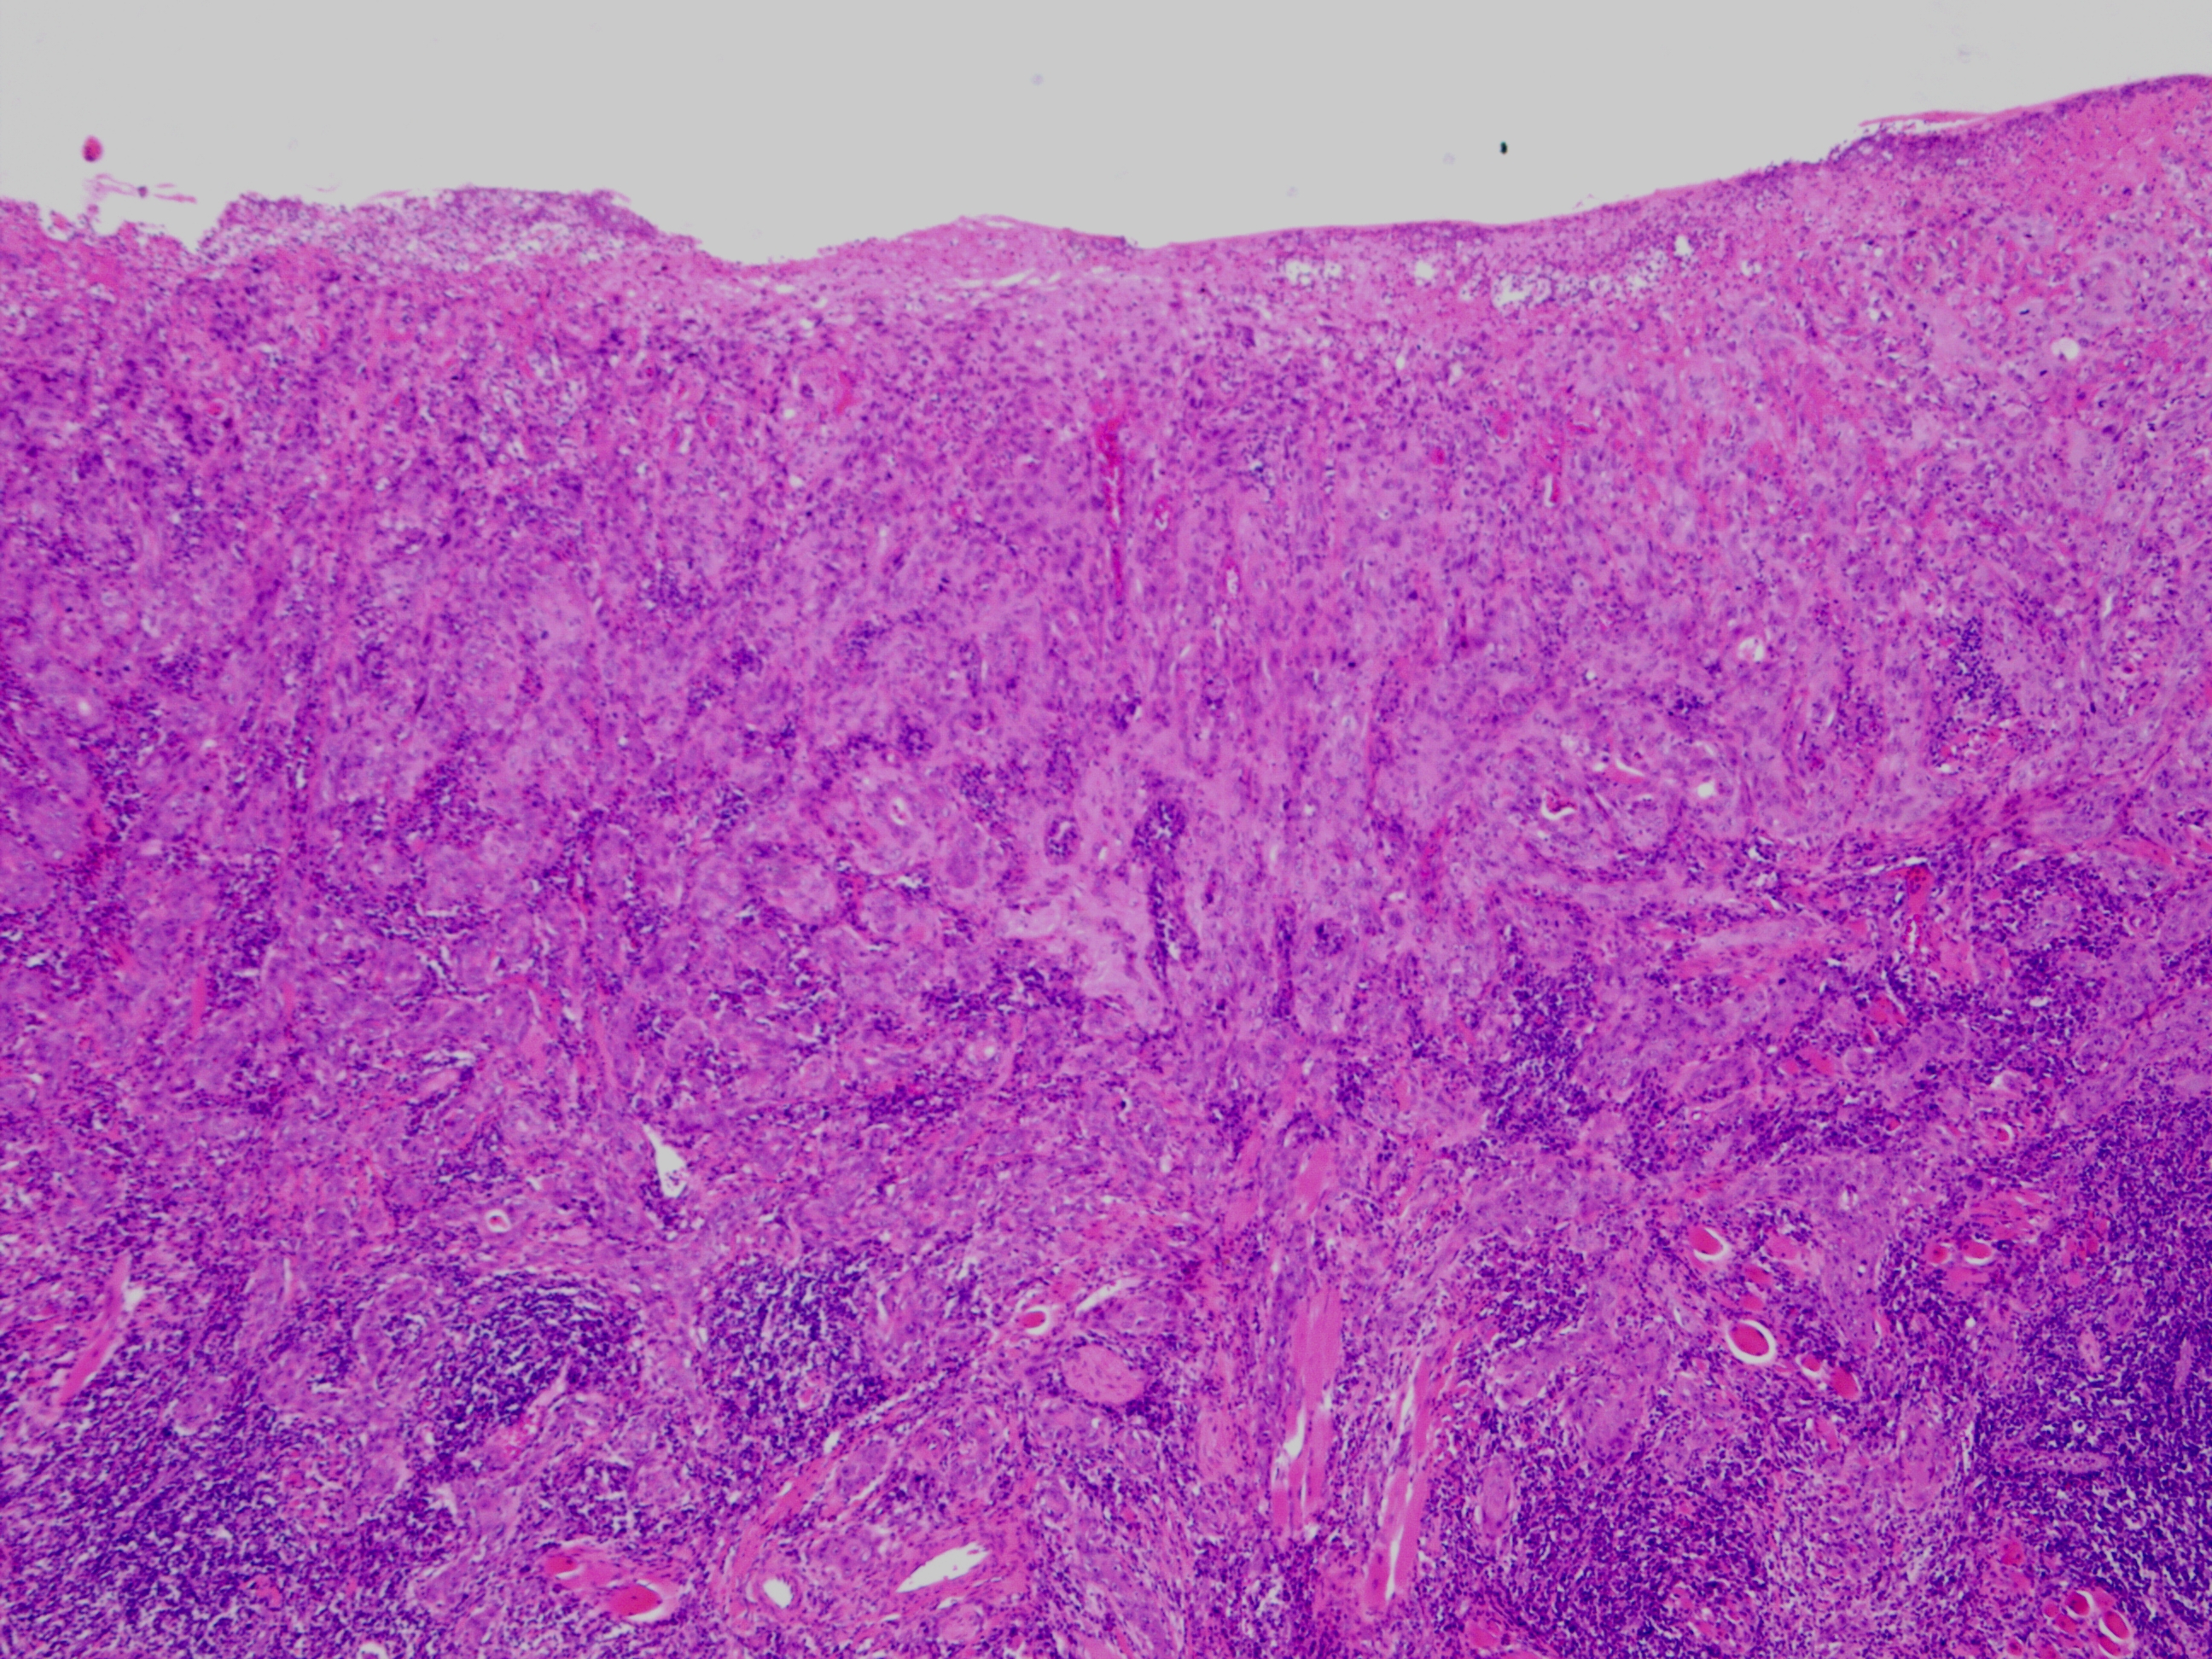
View 1: ×40.
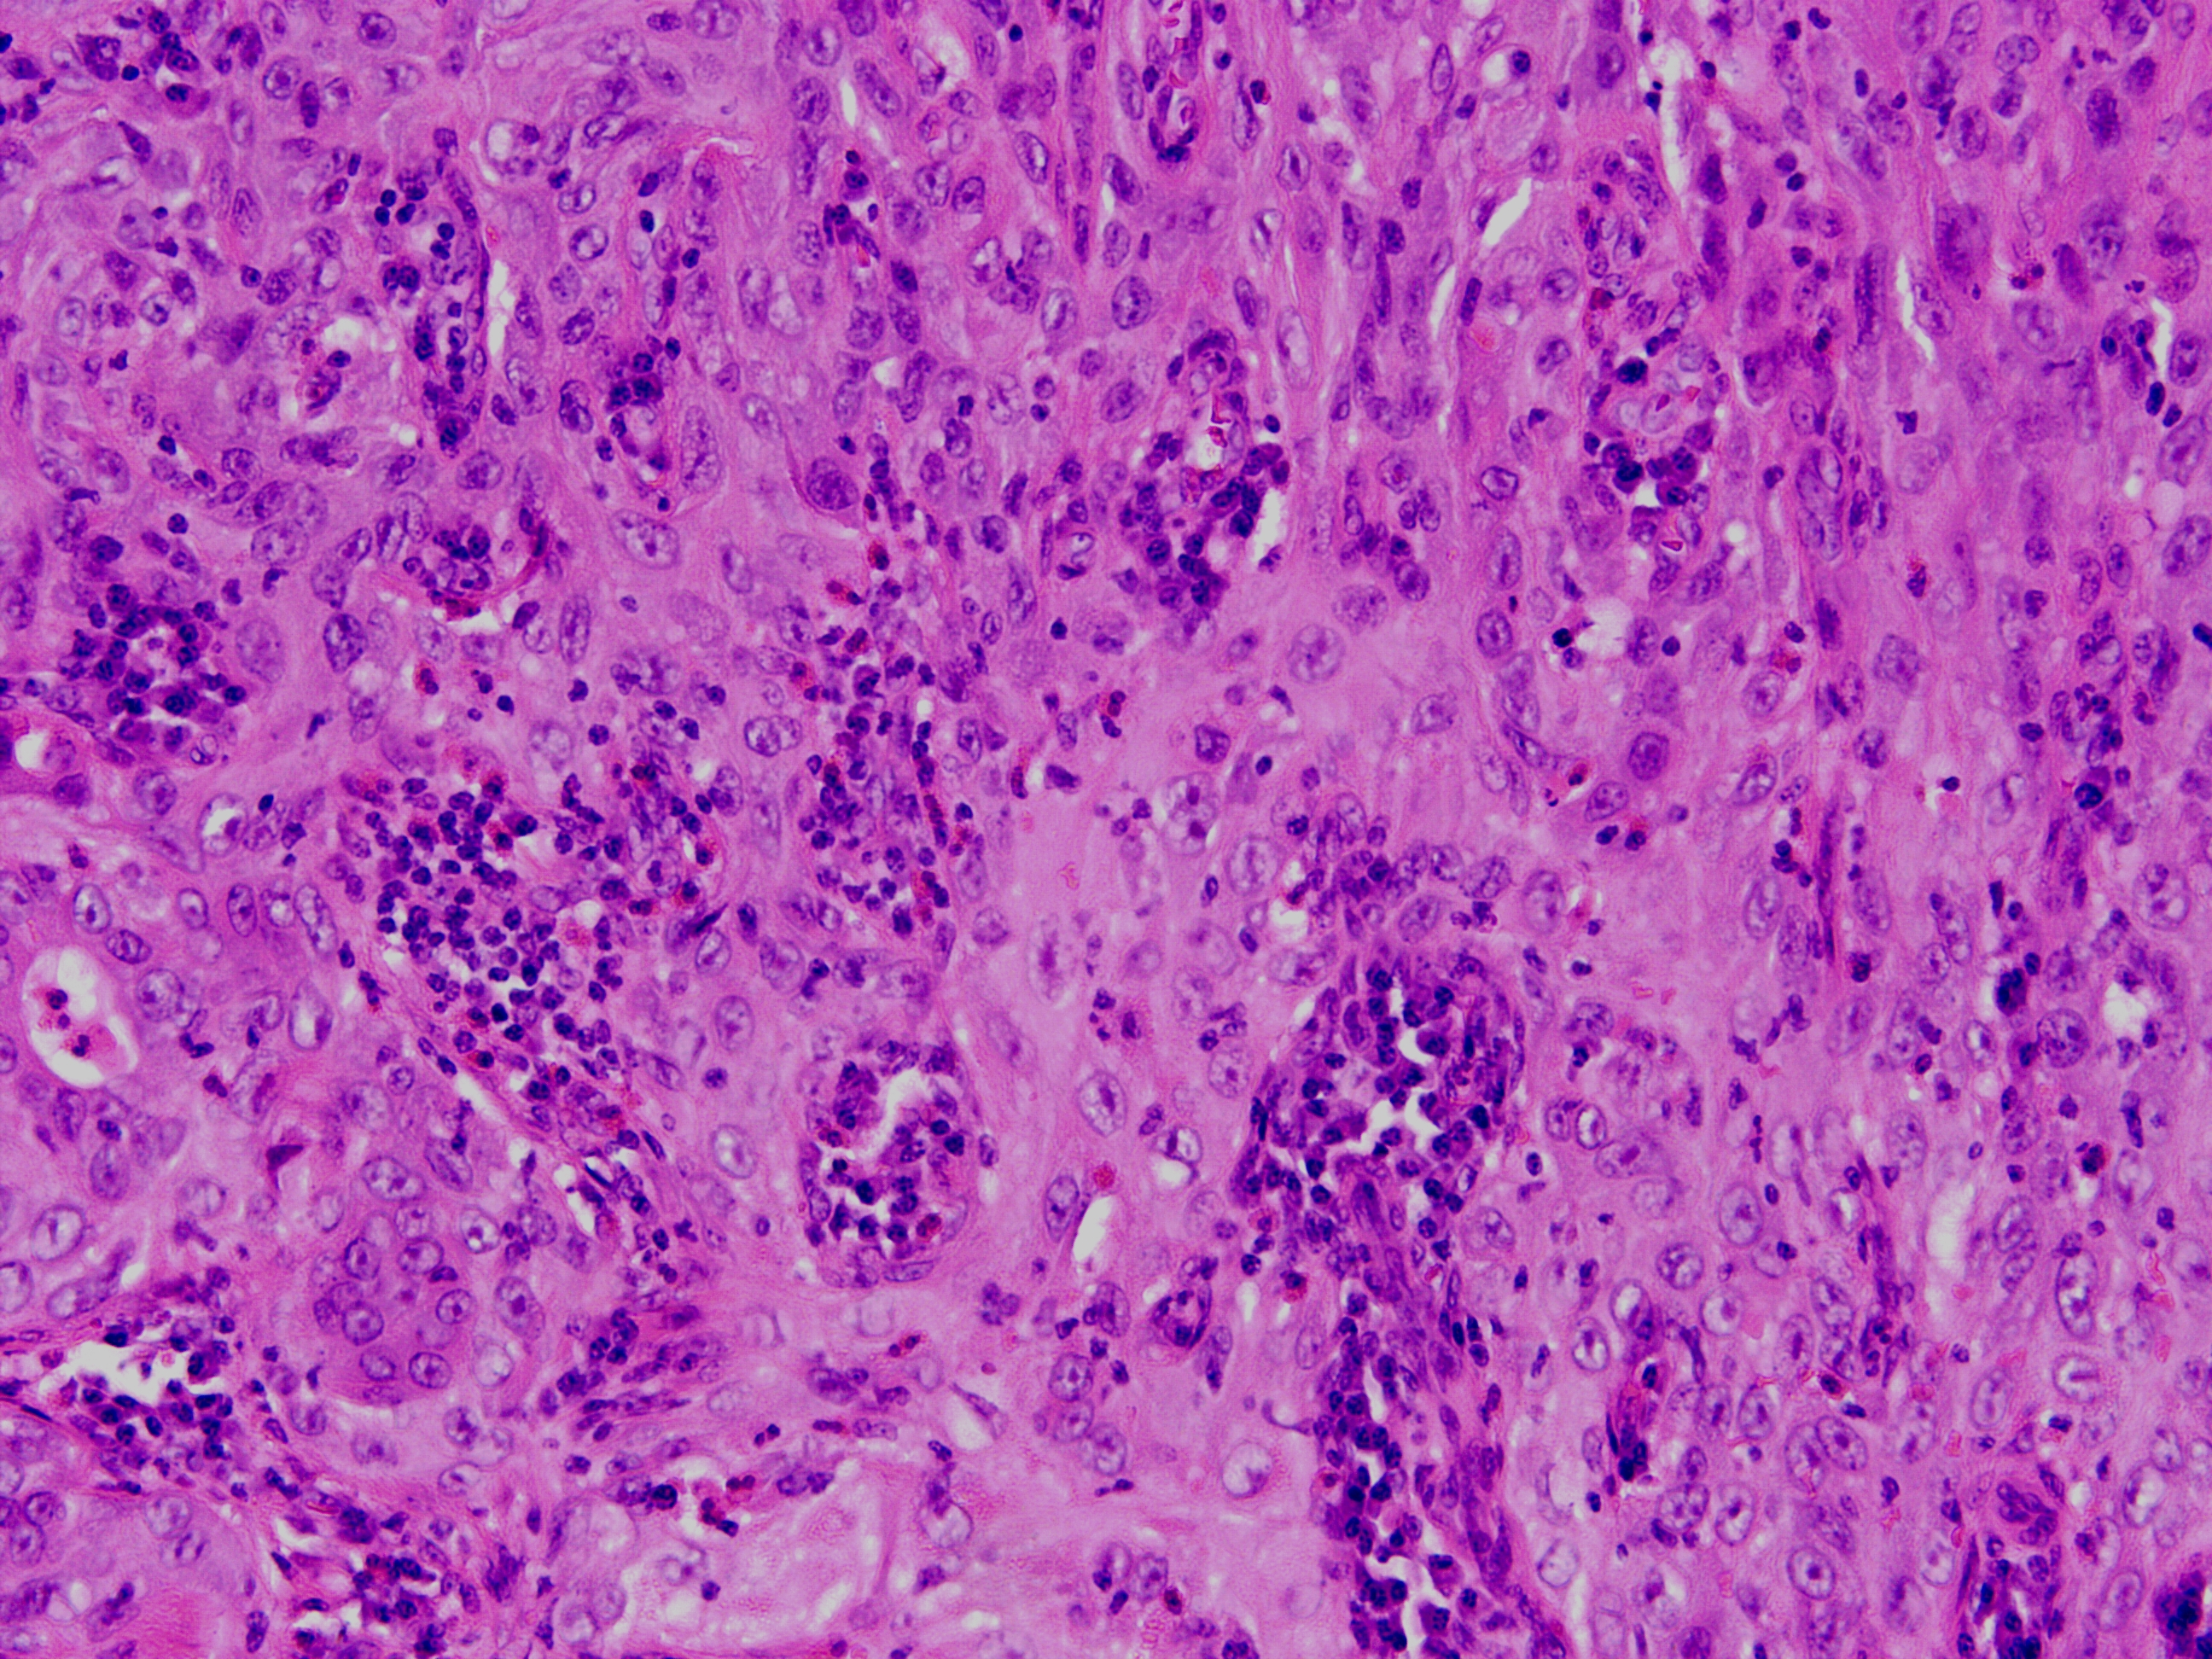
View 2: ×200.
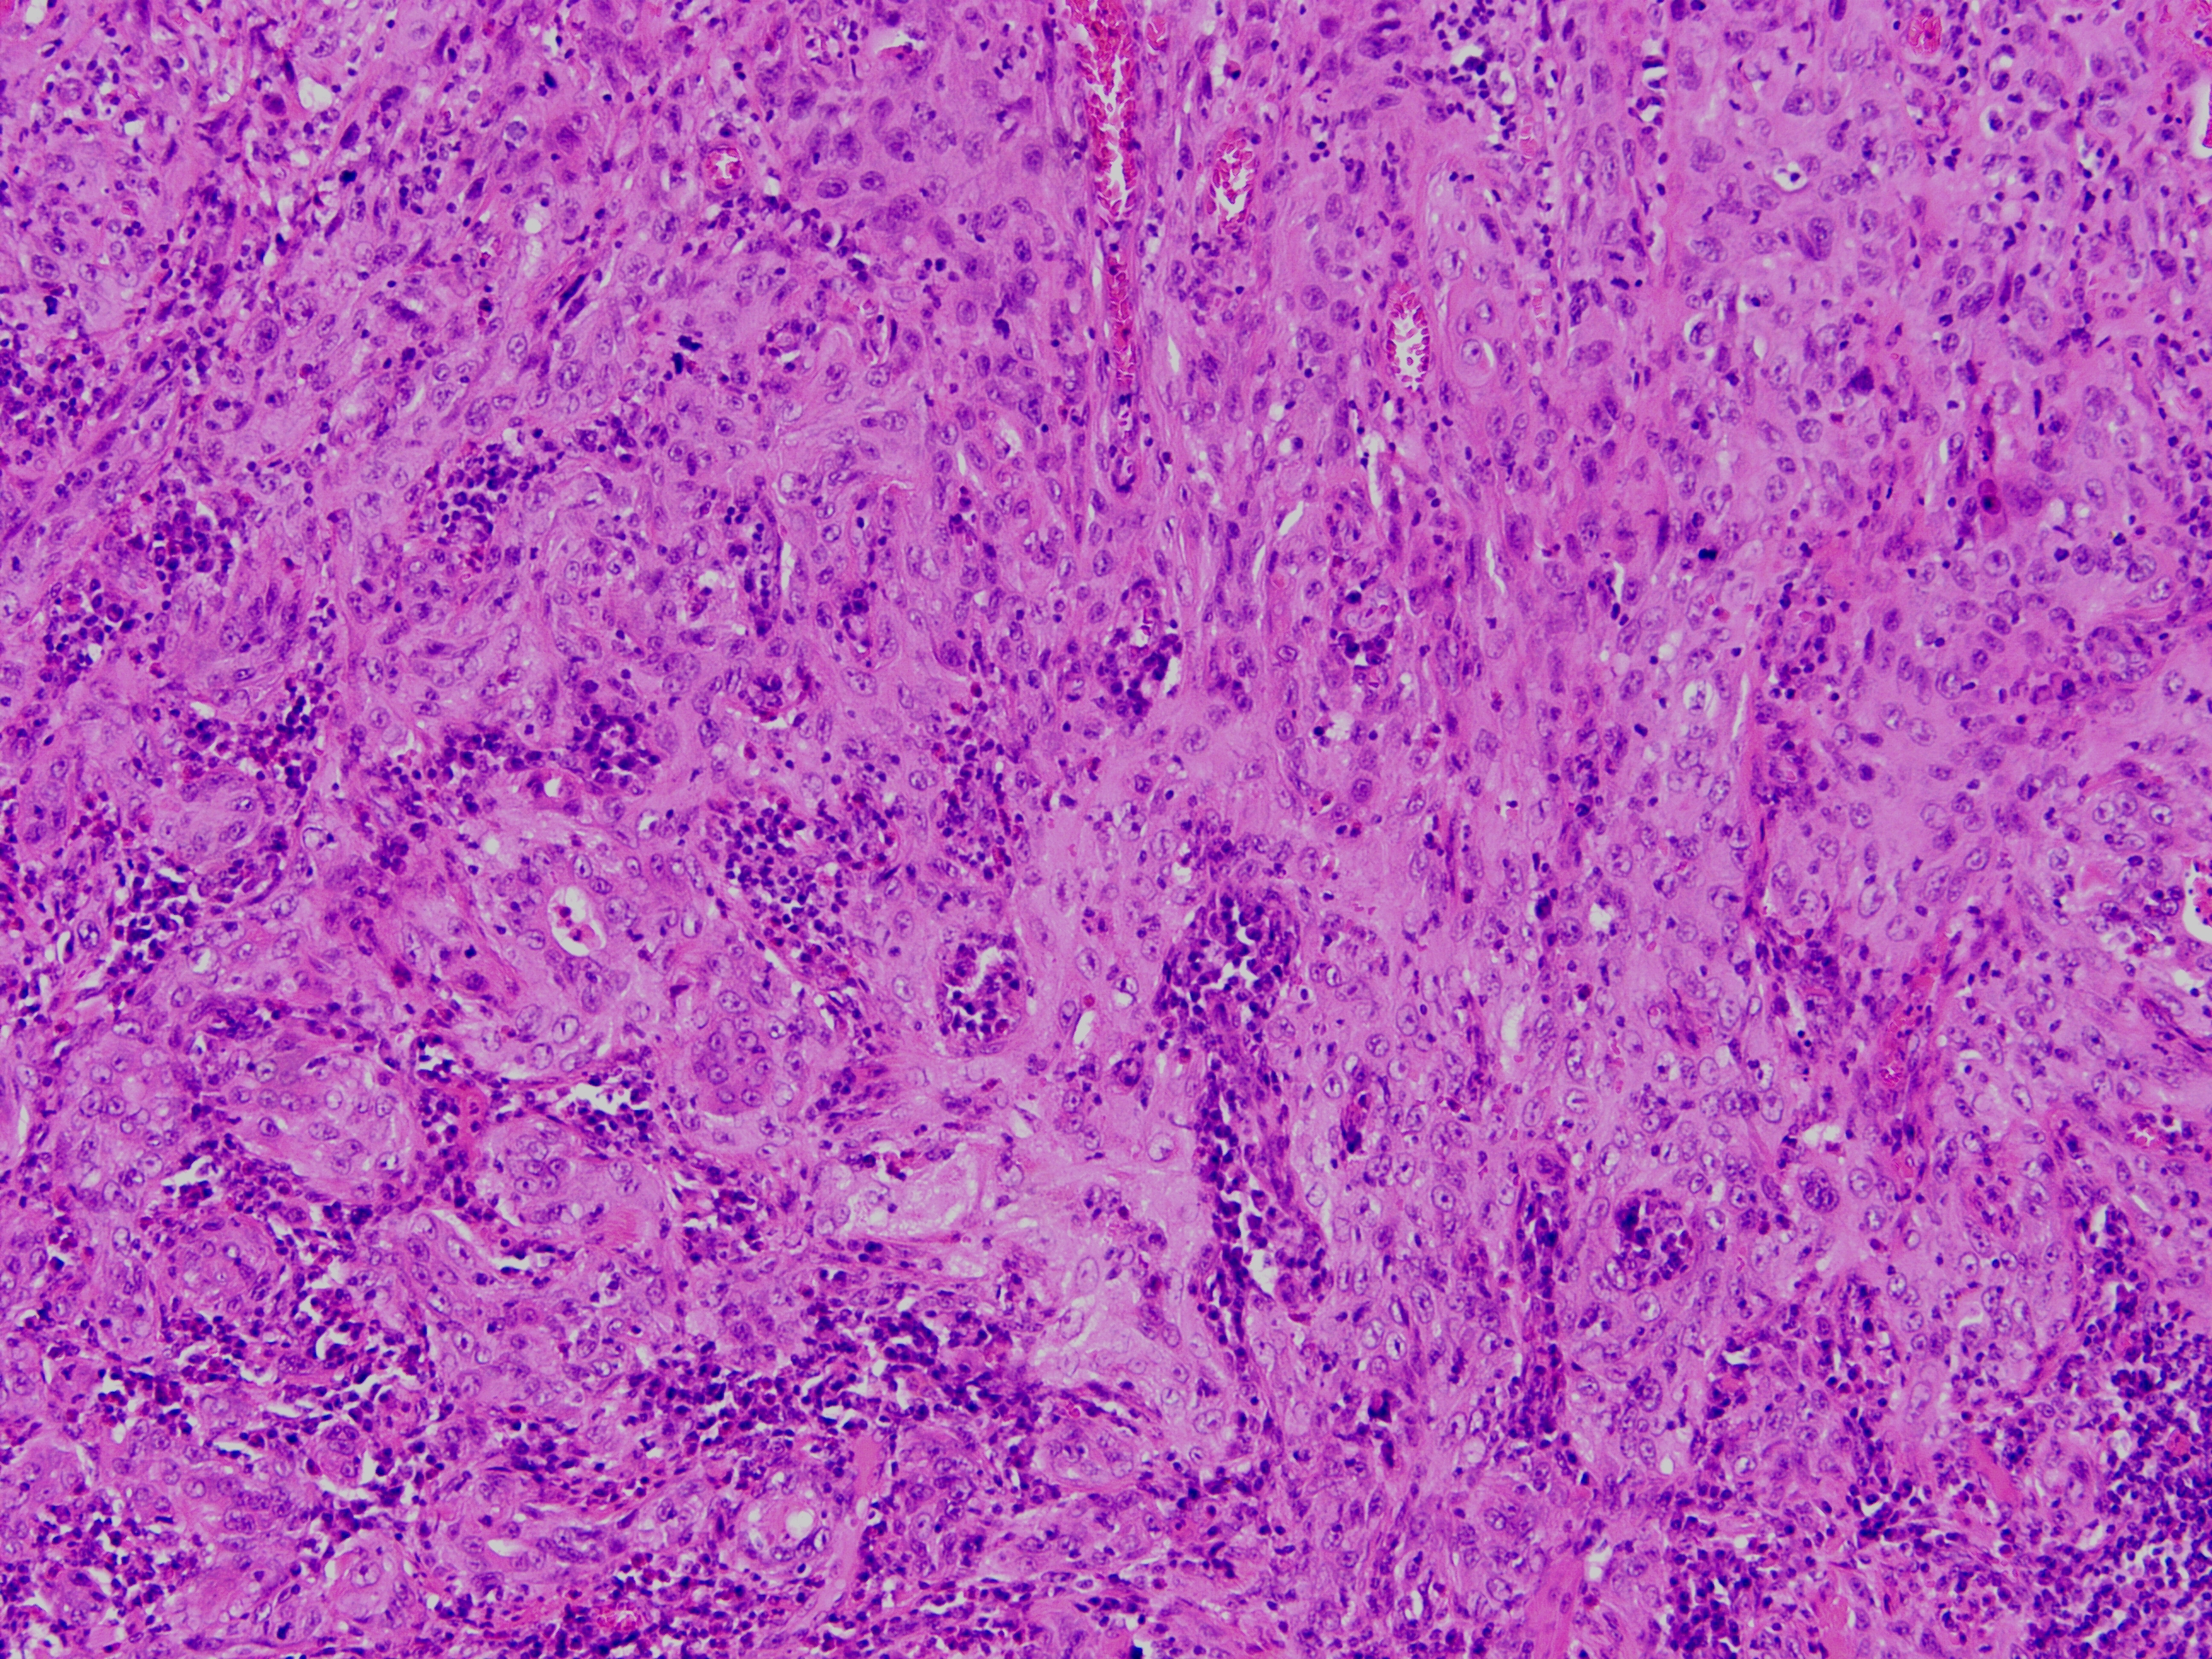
View 3: ×100.
Paraffin section from the tongue, H&E: three microscope photos from the core of the tumor.
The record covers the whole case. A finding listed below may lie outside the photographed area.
The tumor was diagnosed as moderately differentiated squamous cell carcinoma of the tongue. The record also documents regional lymph node metastasis. No evidence of perineural invasion or intravascular tumor emboli is recorded. The surgical margin was recorded as negative.